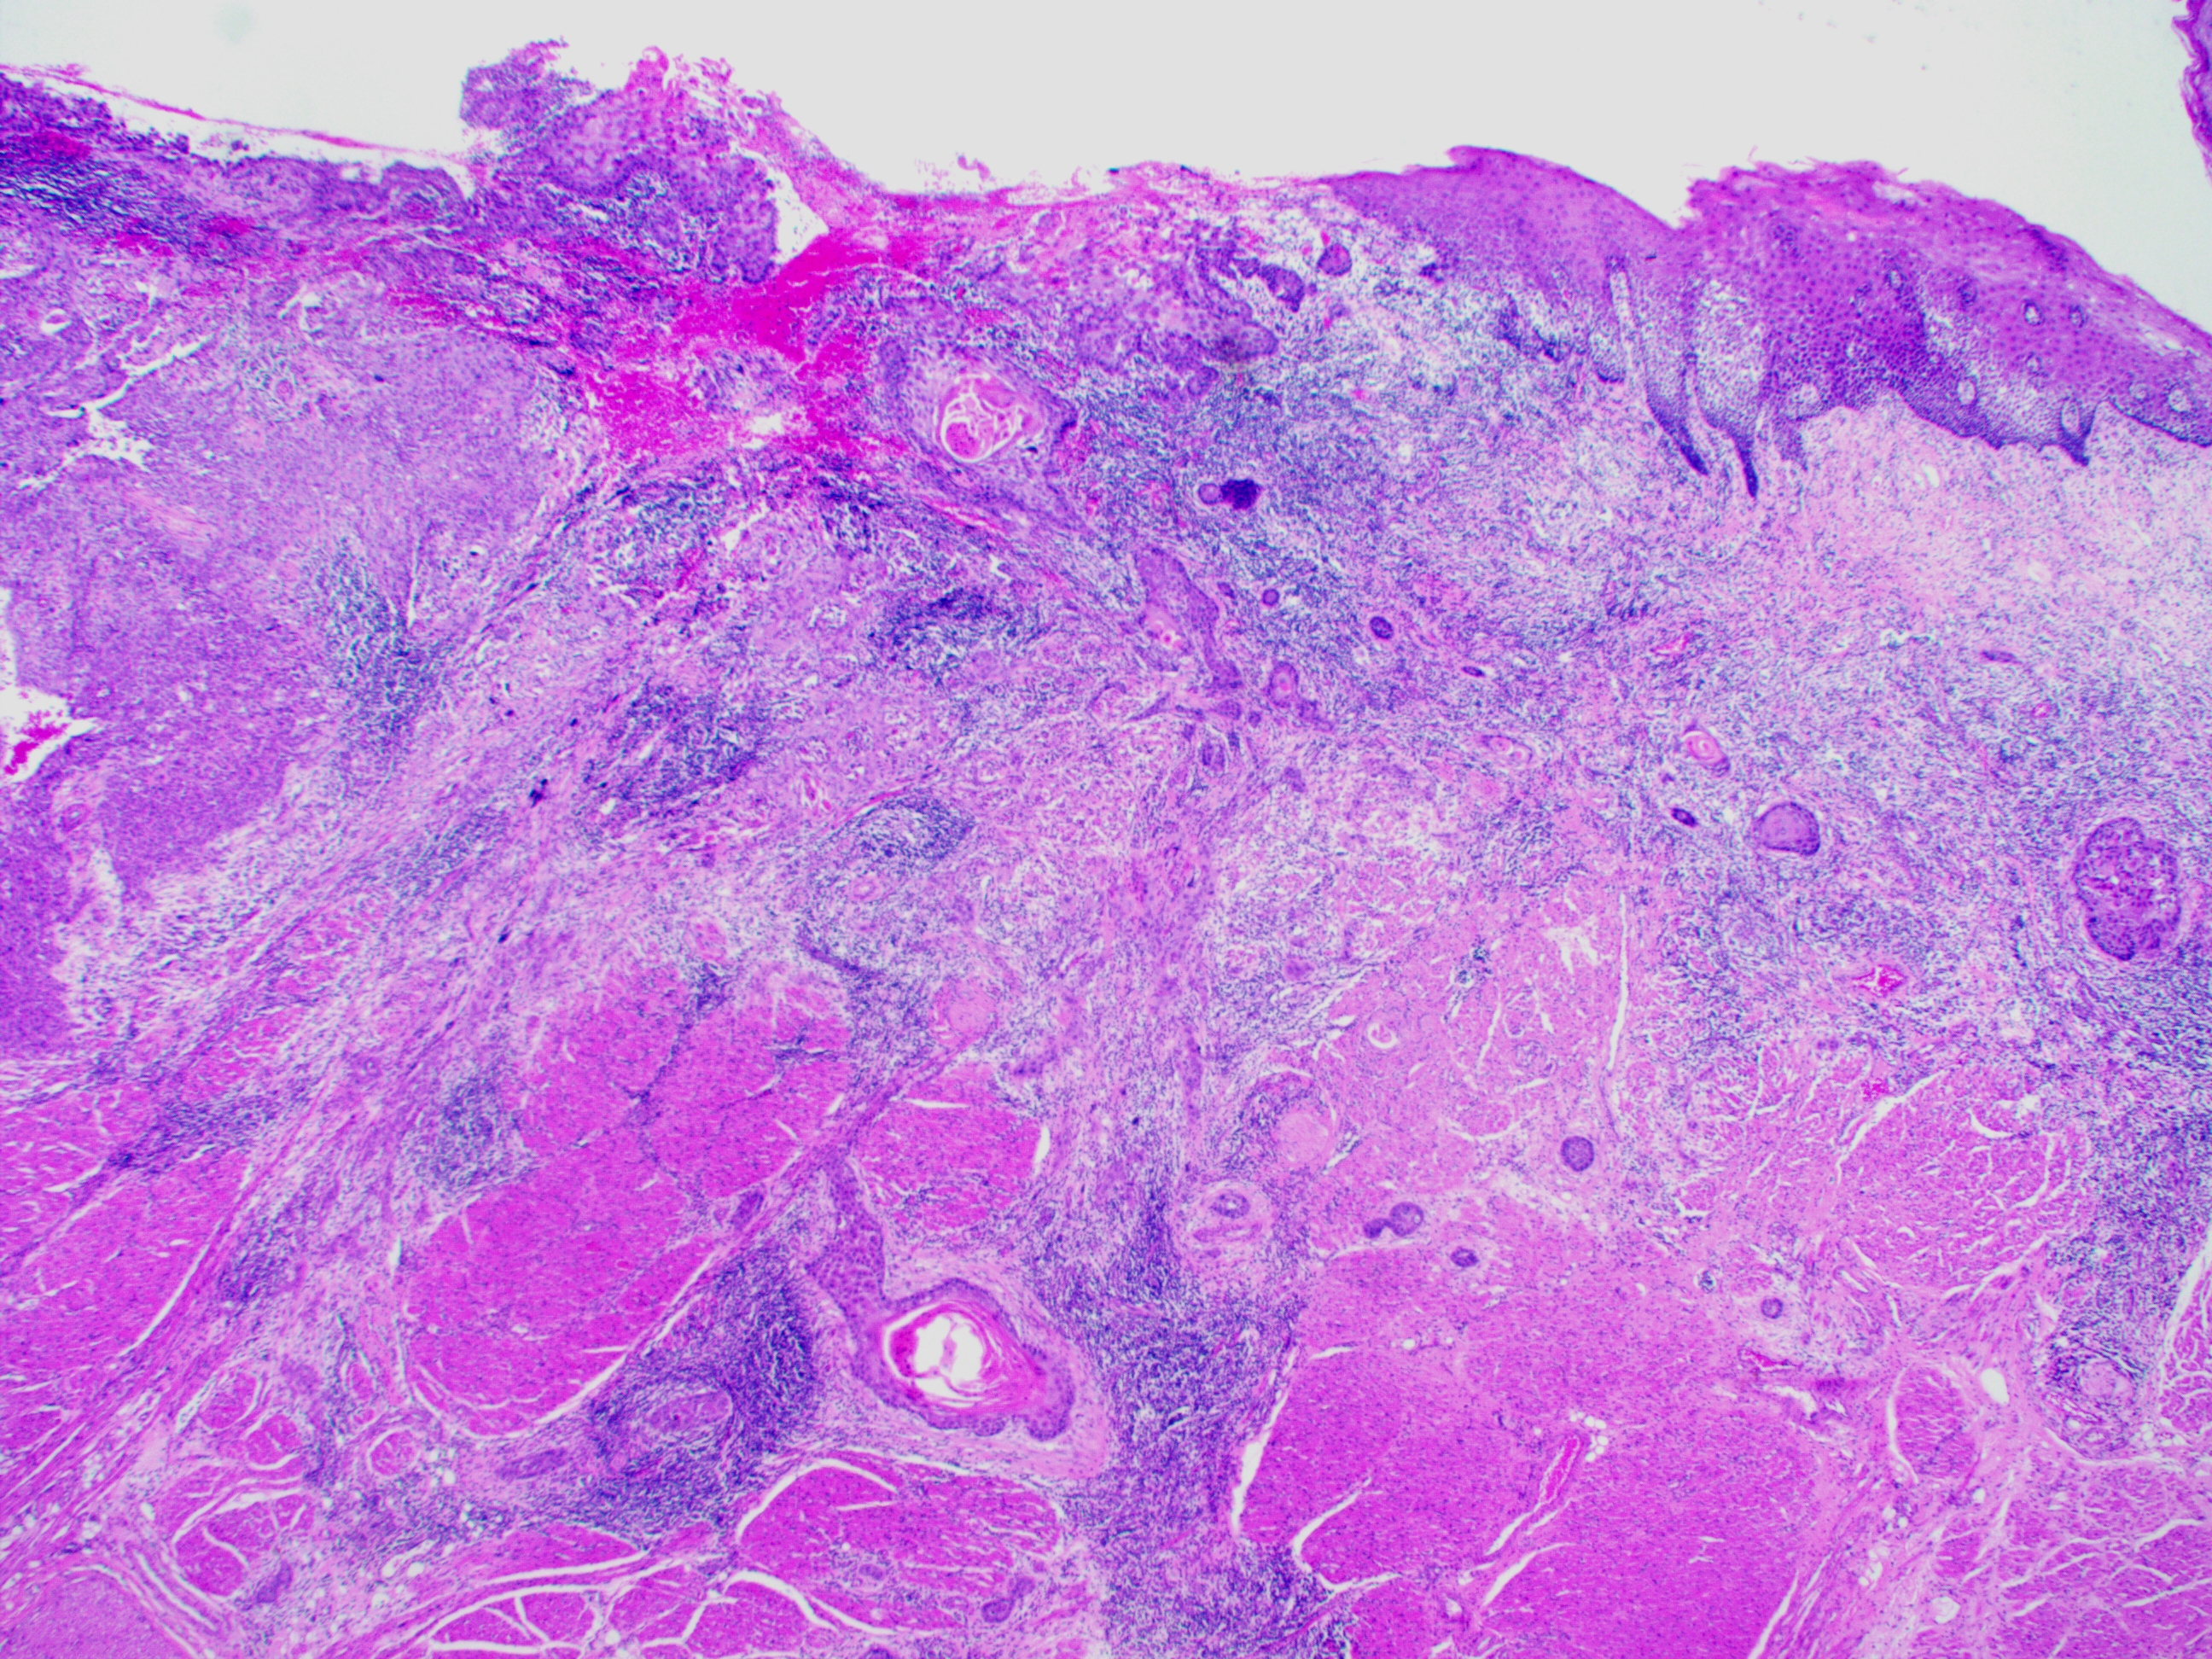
Figure 1. H&E, 2× objective.
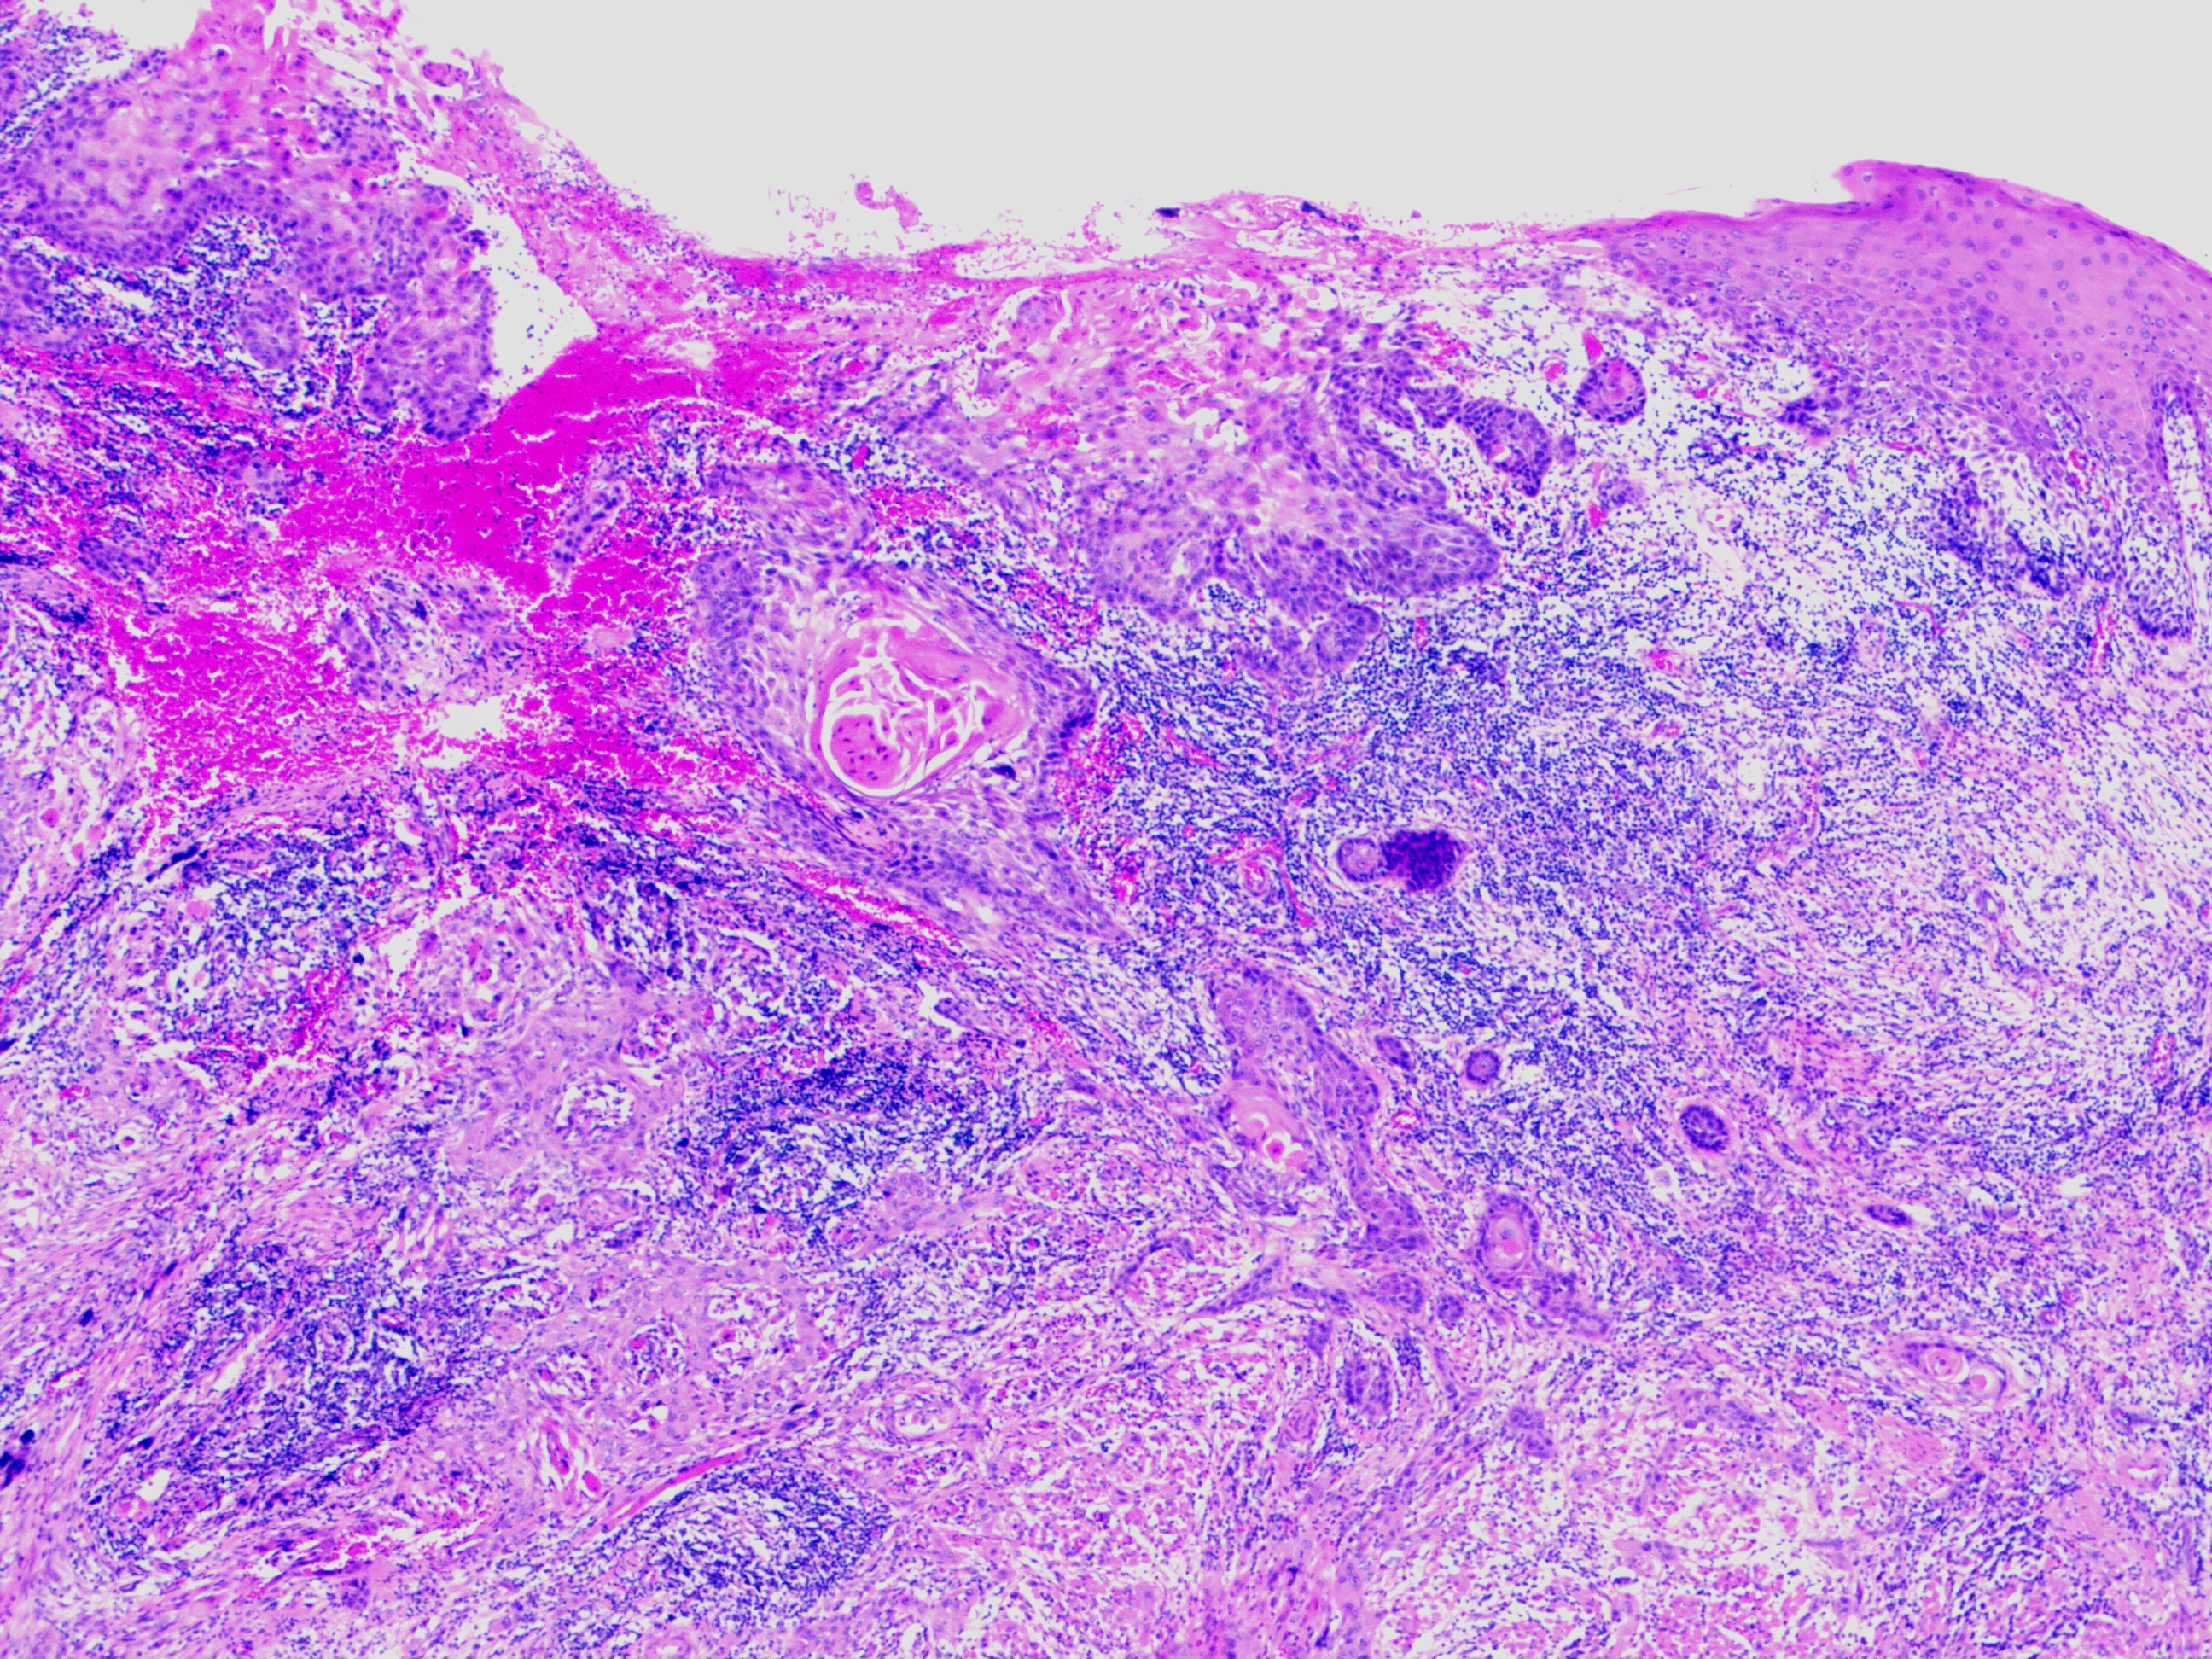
Figure 2. H&E, 4× objective.
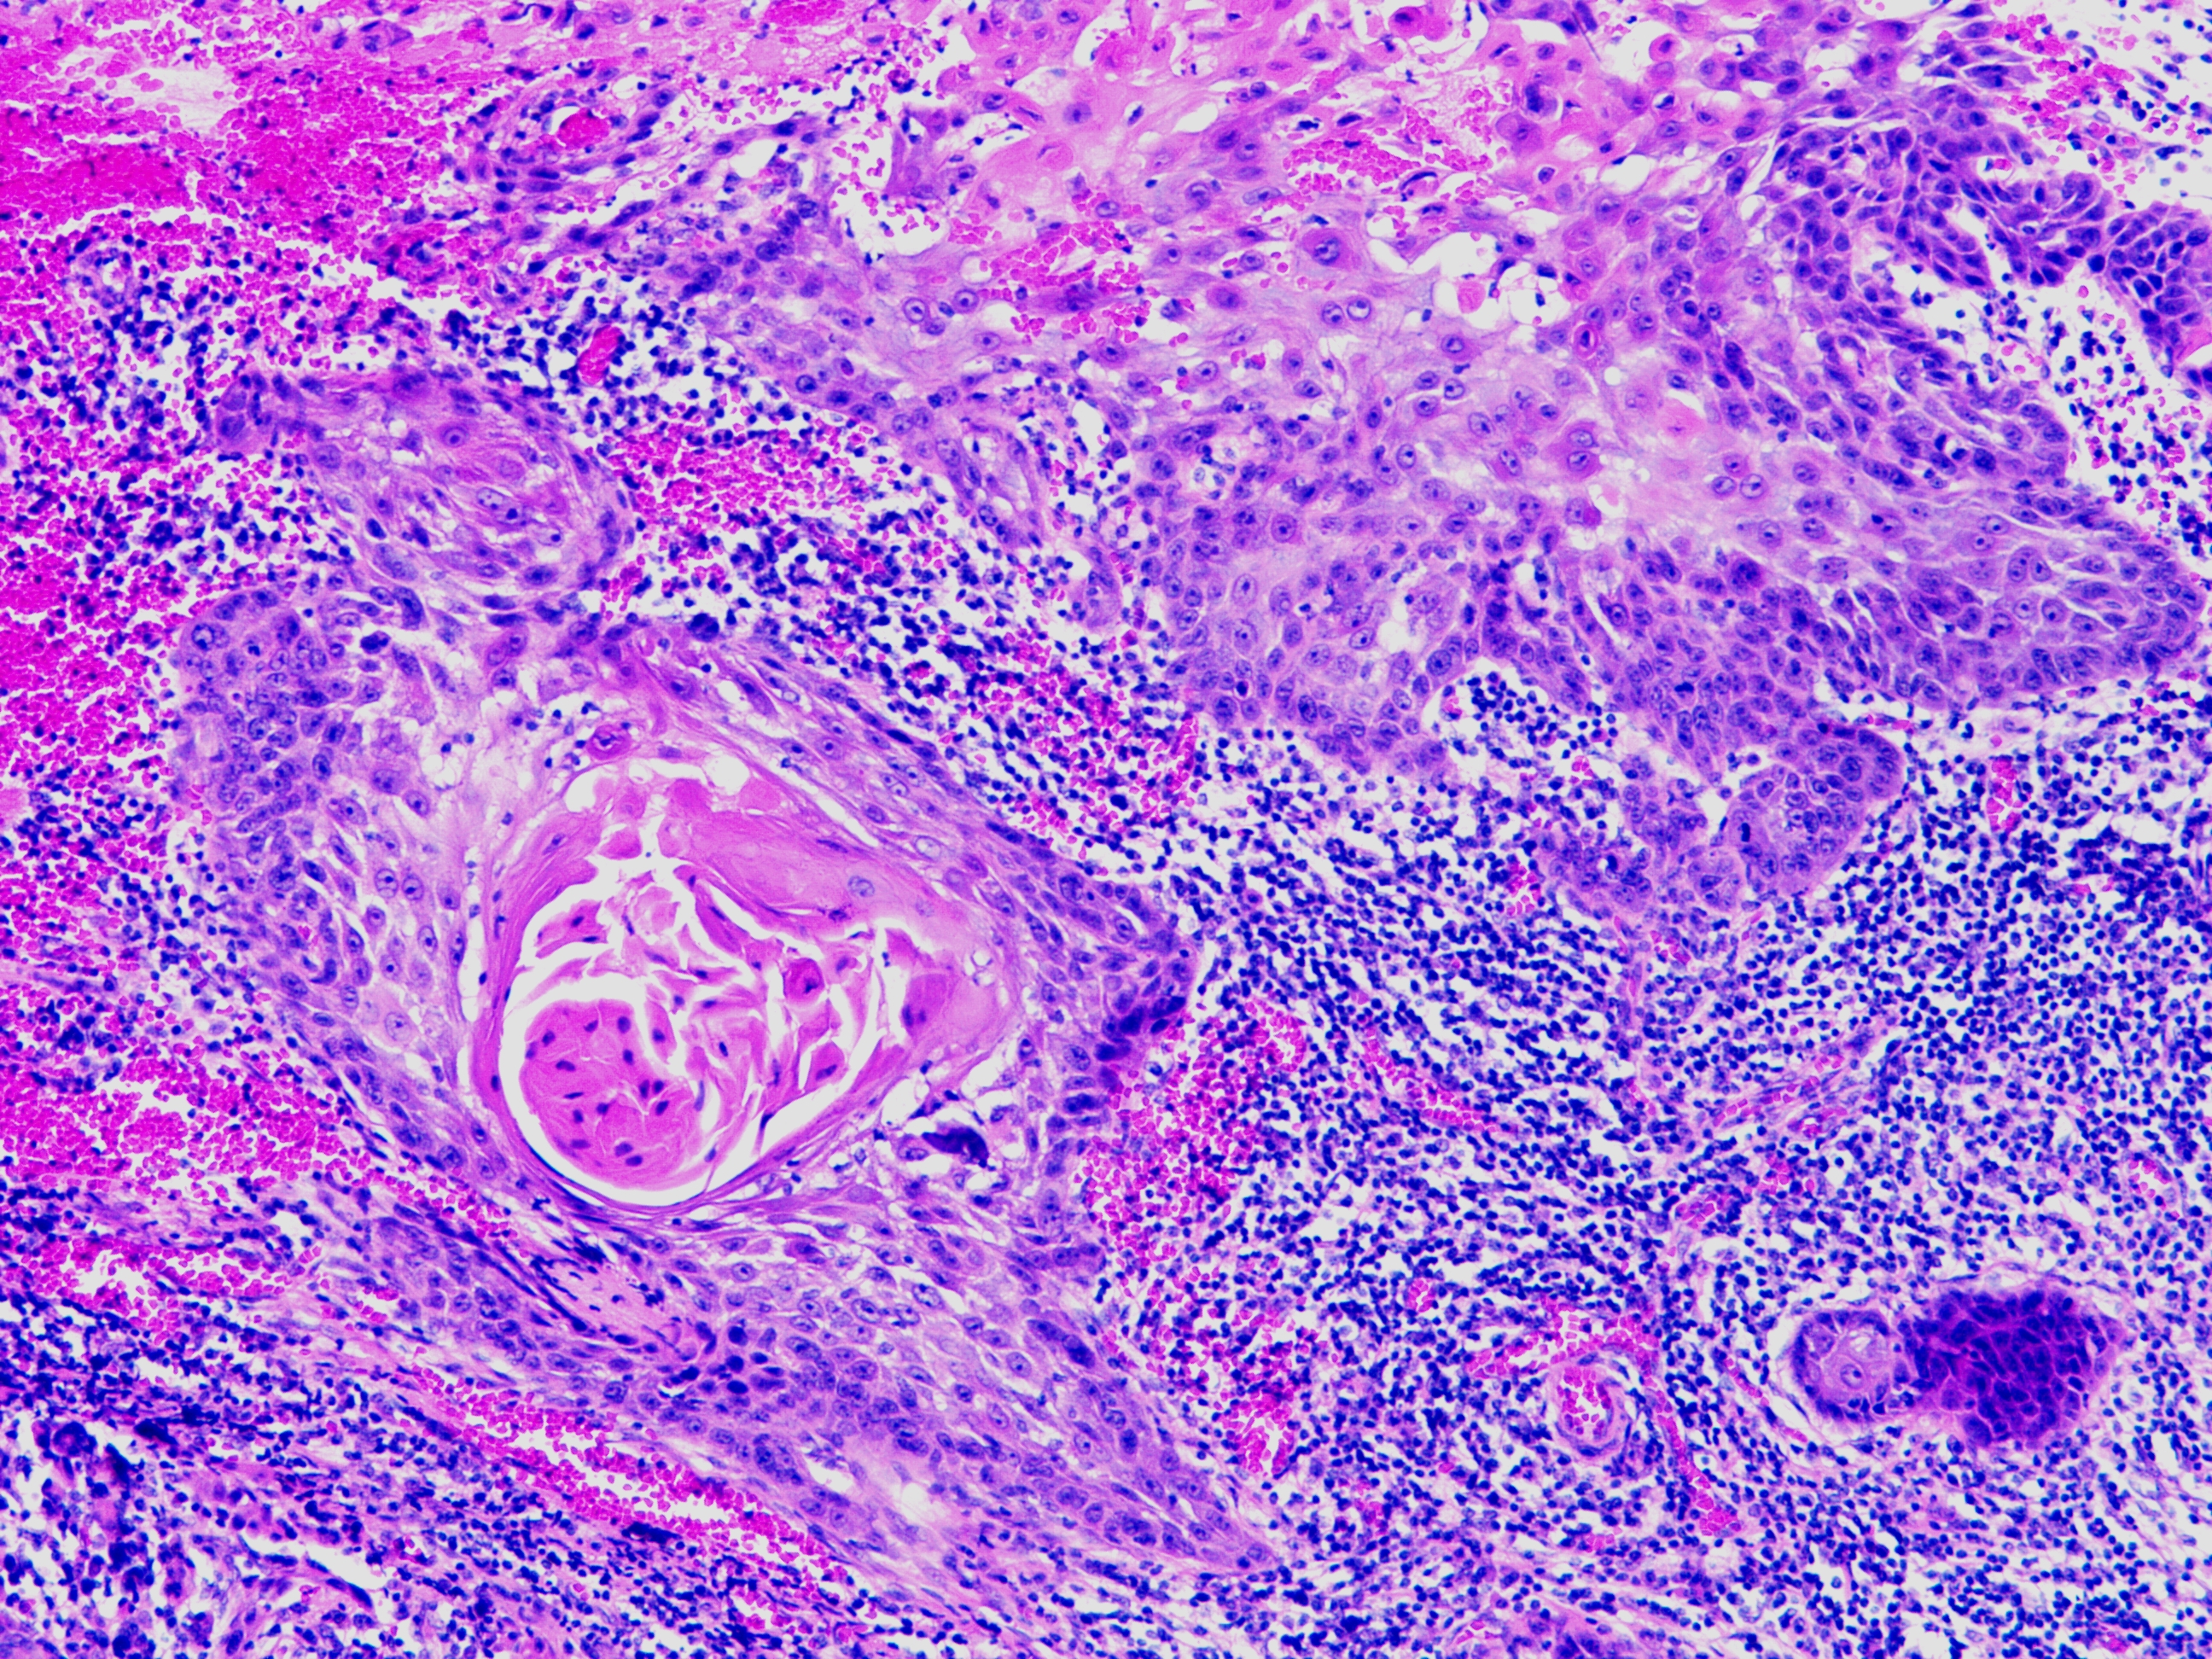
Figure 3. H&E, 10× objective.
H&E section from the tongue showing the lesion.
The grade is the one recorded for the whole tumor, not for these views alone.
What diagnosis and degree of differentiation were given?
Squamous cell carcinoma (SCC), moderately differentiated.